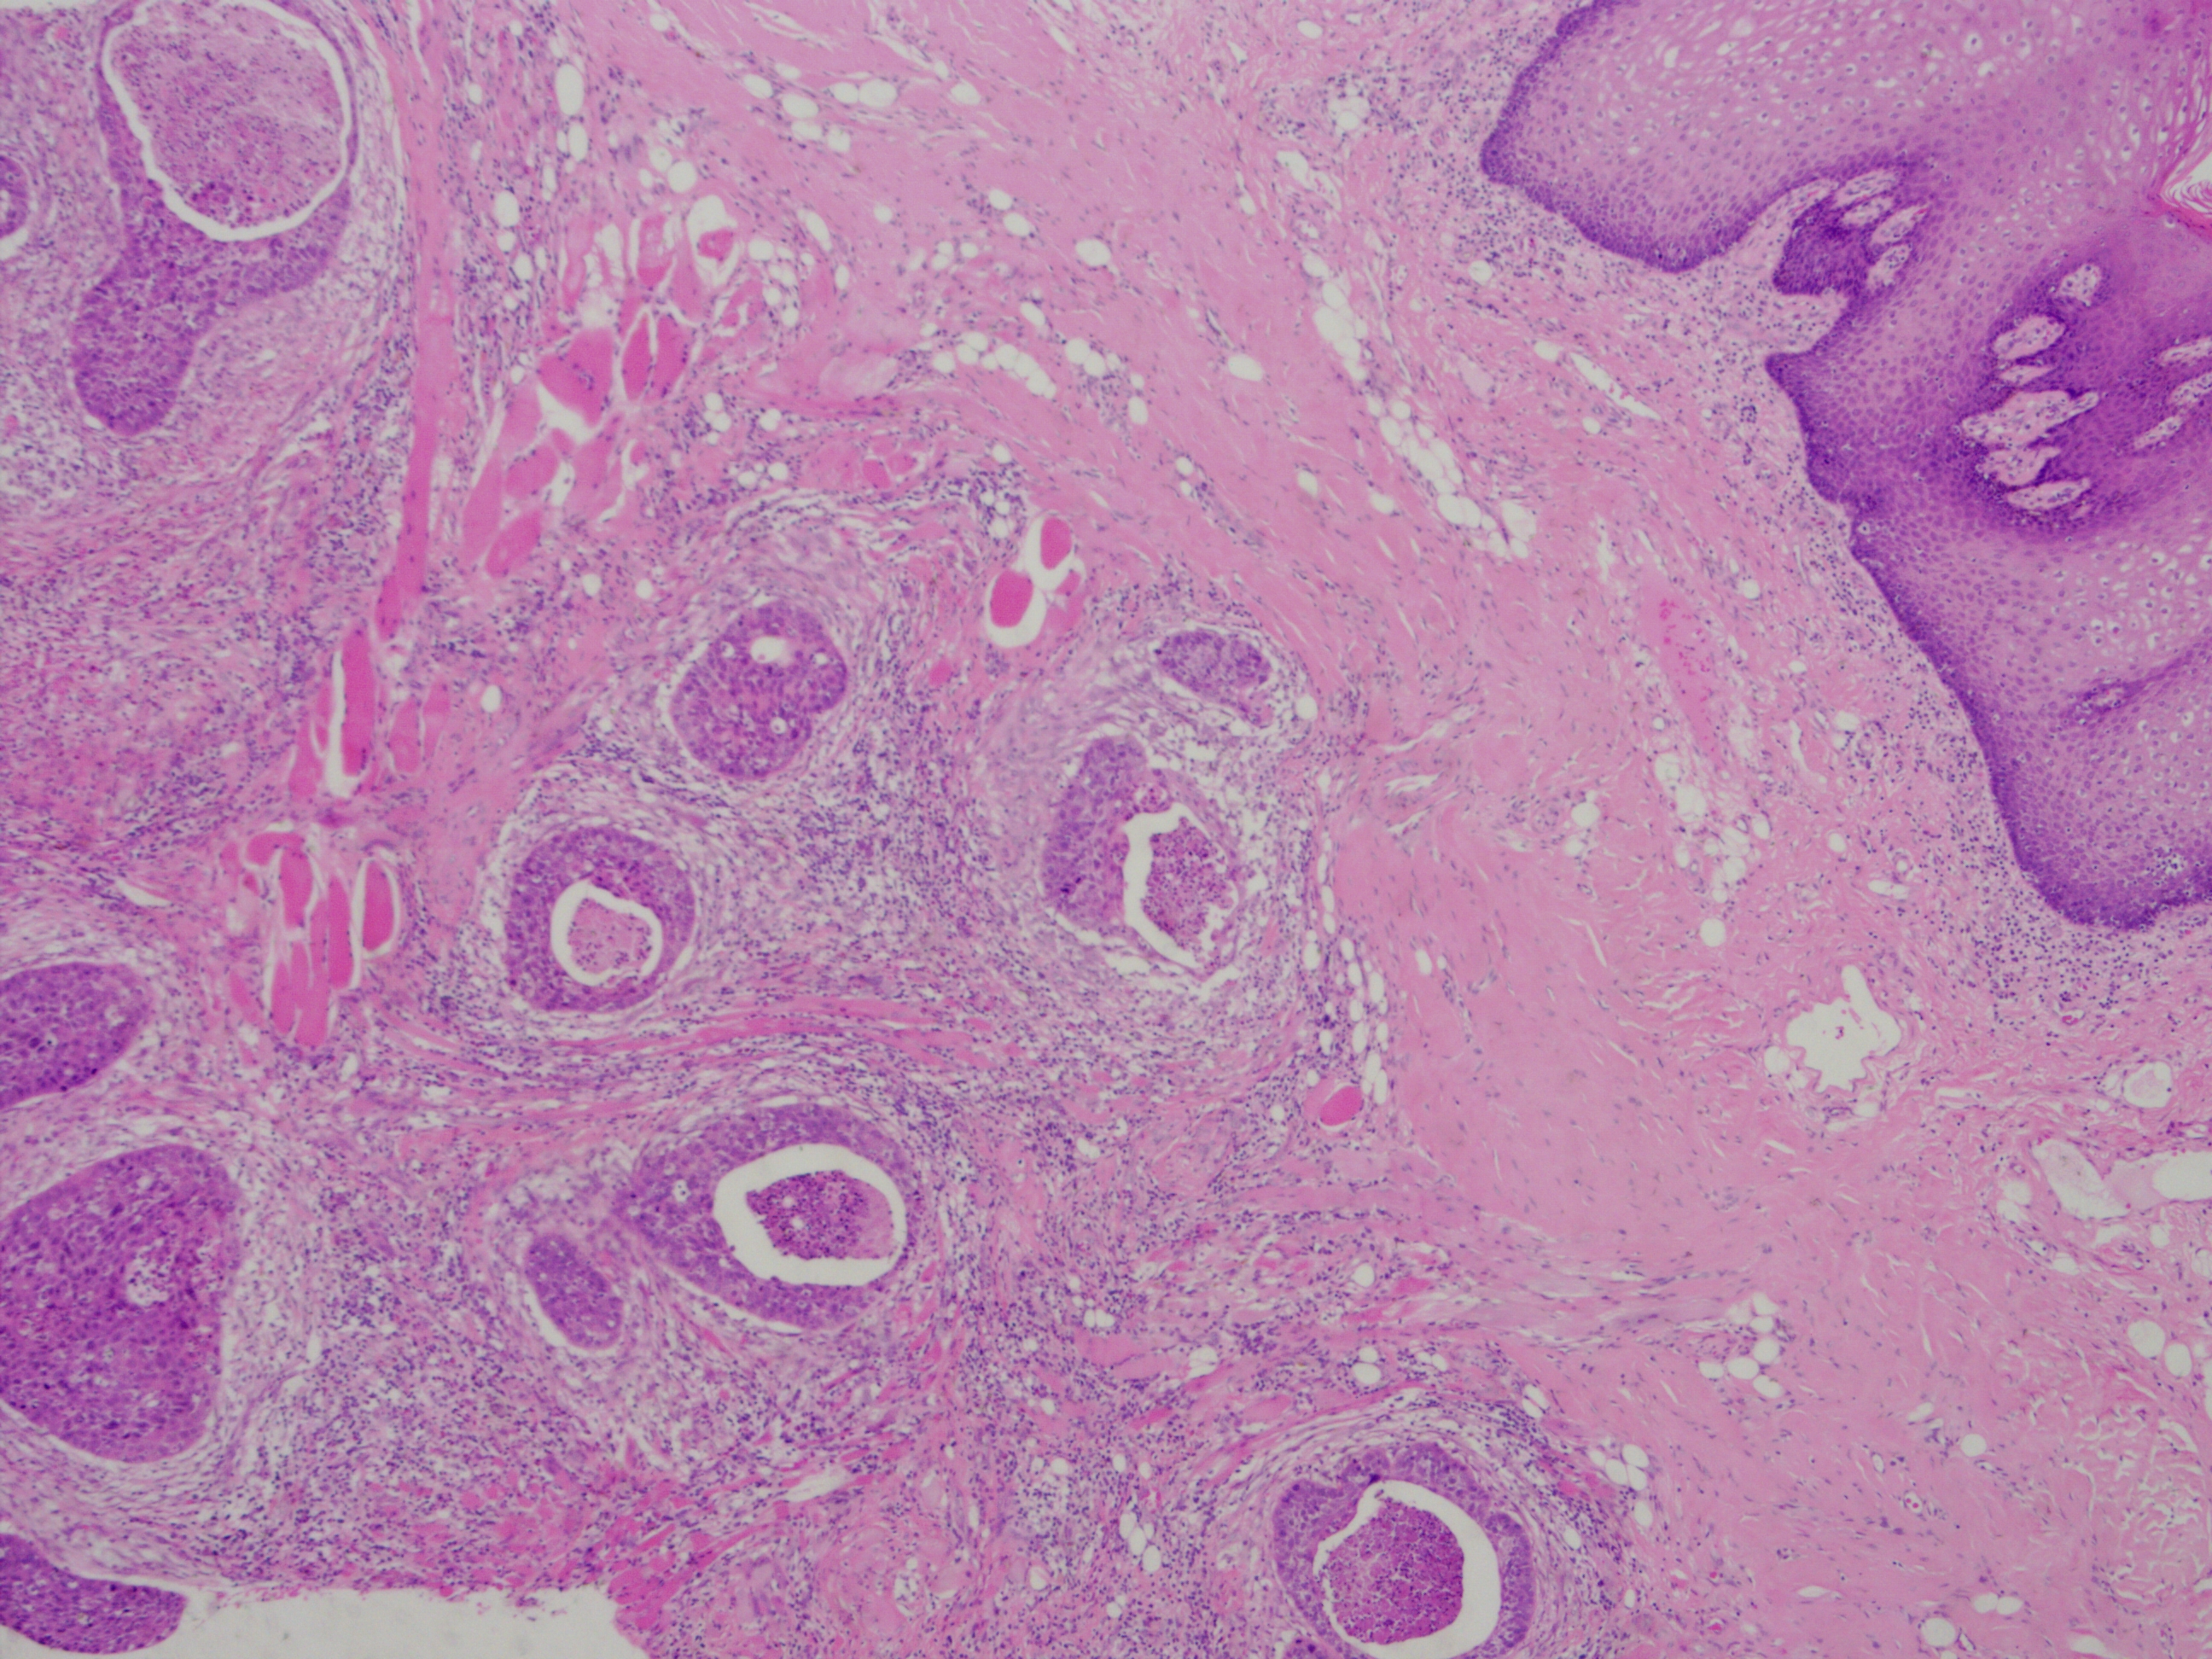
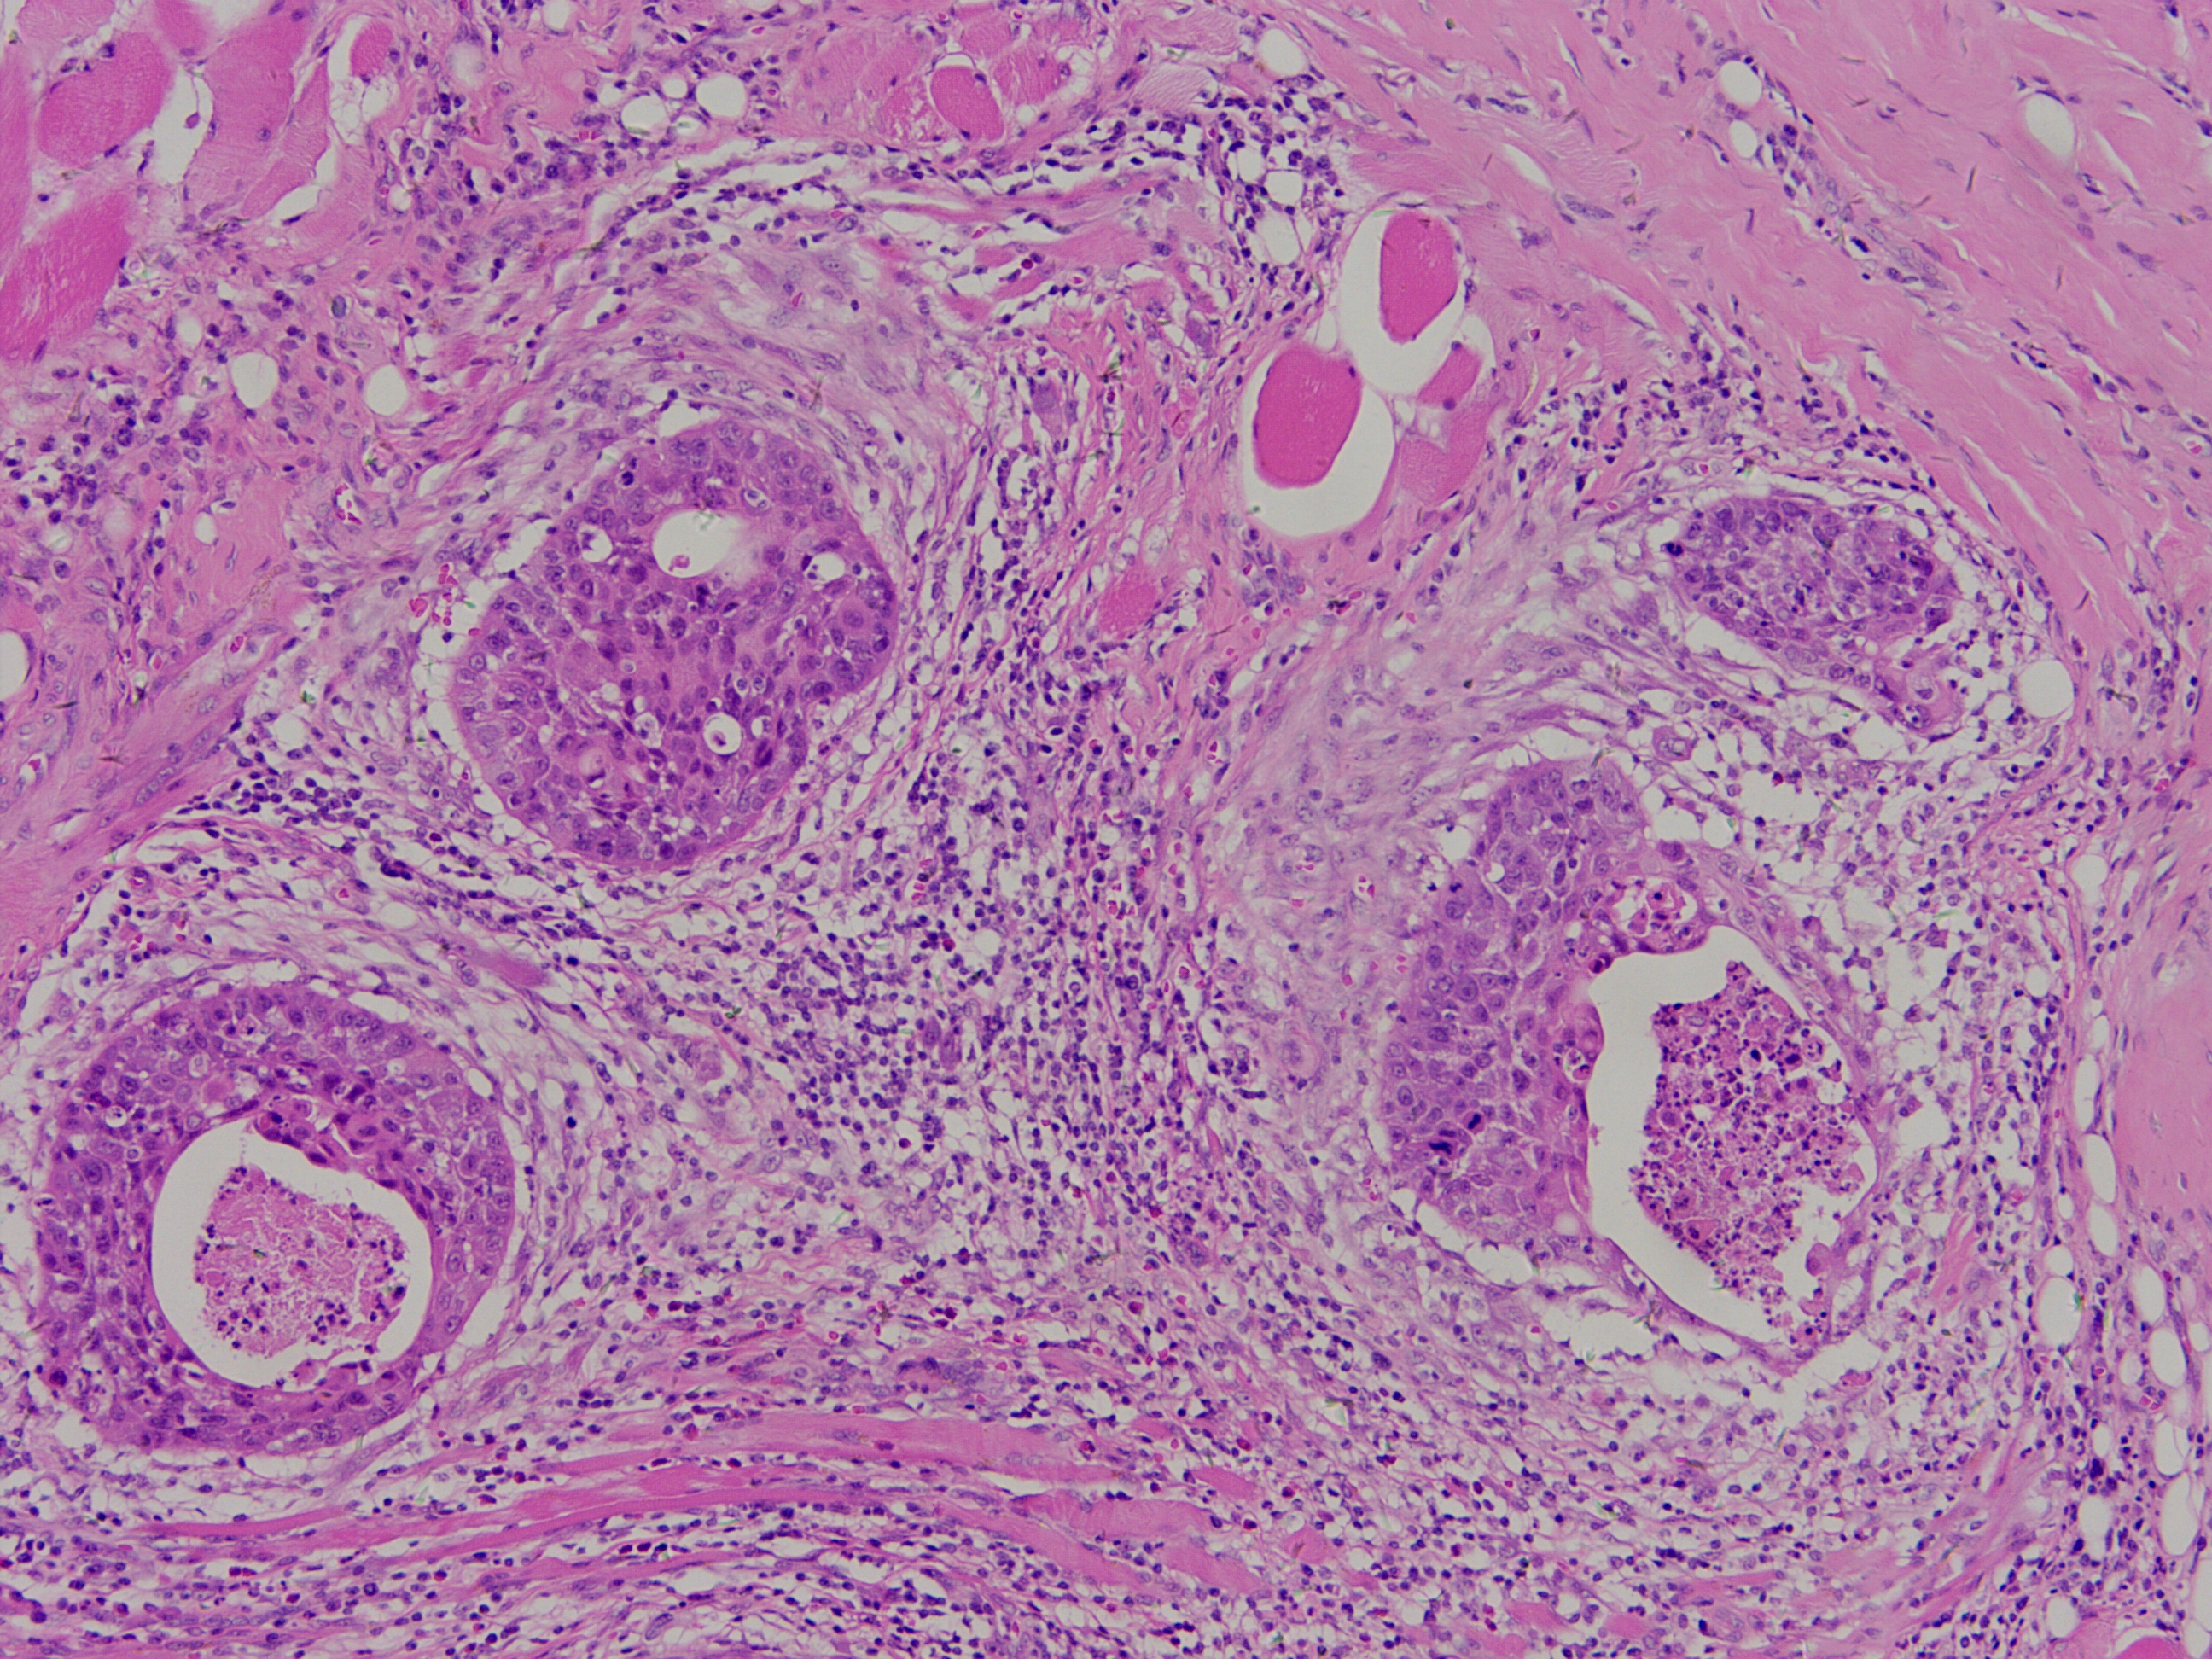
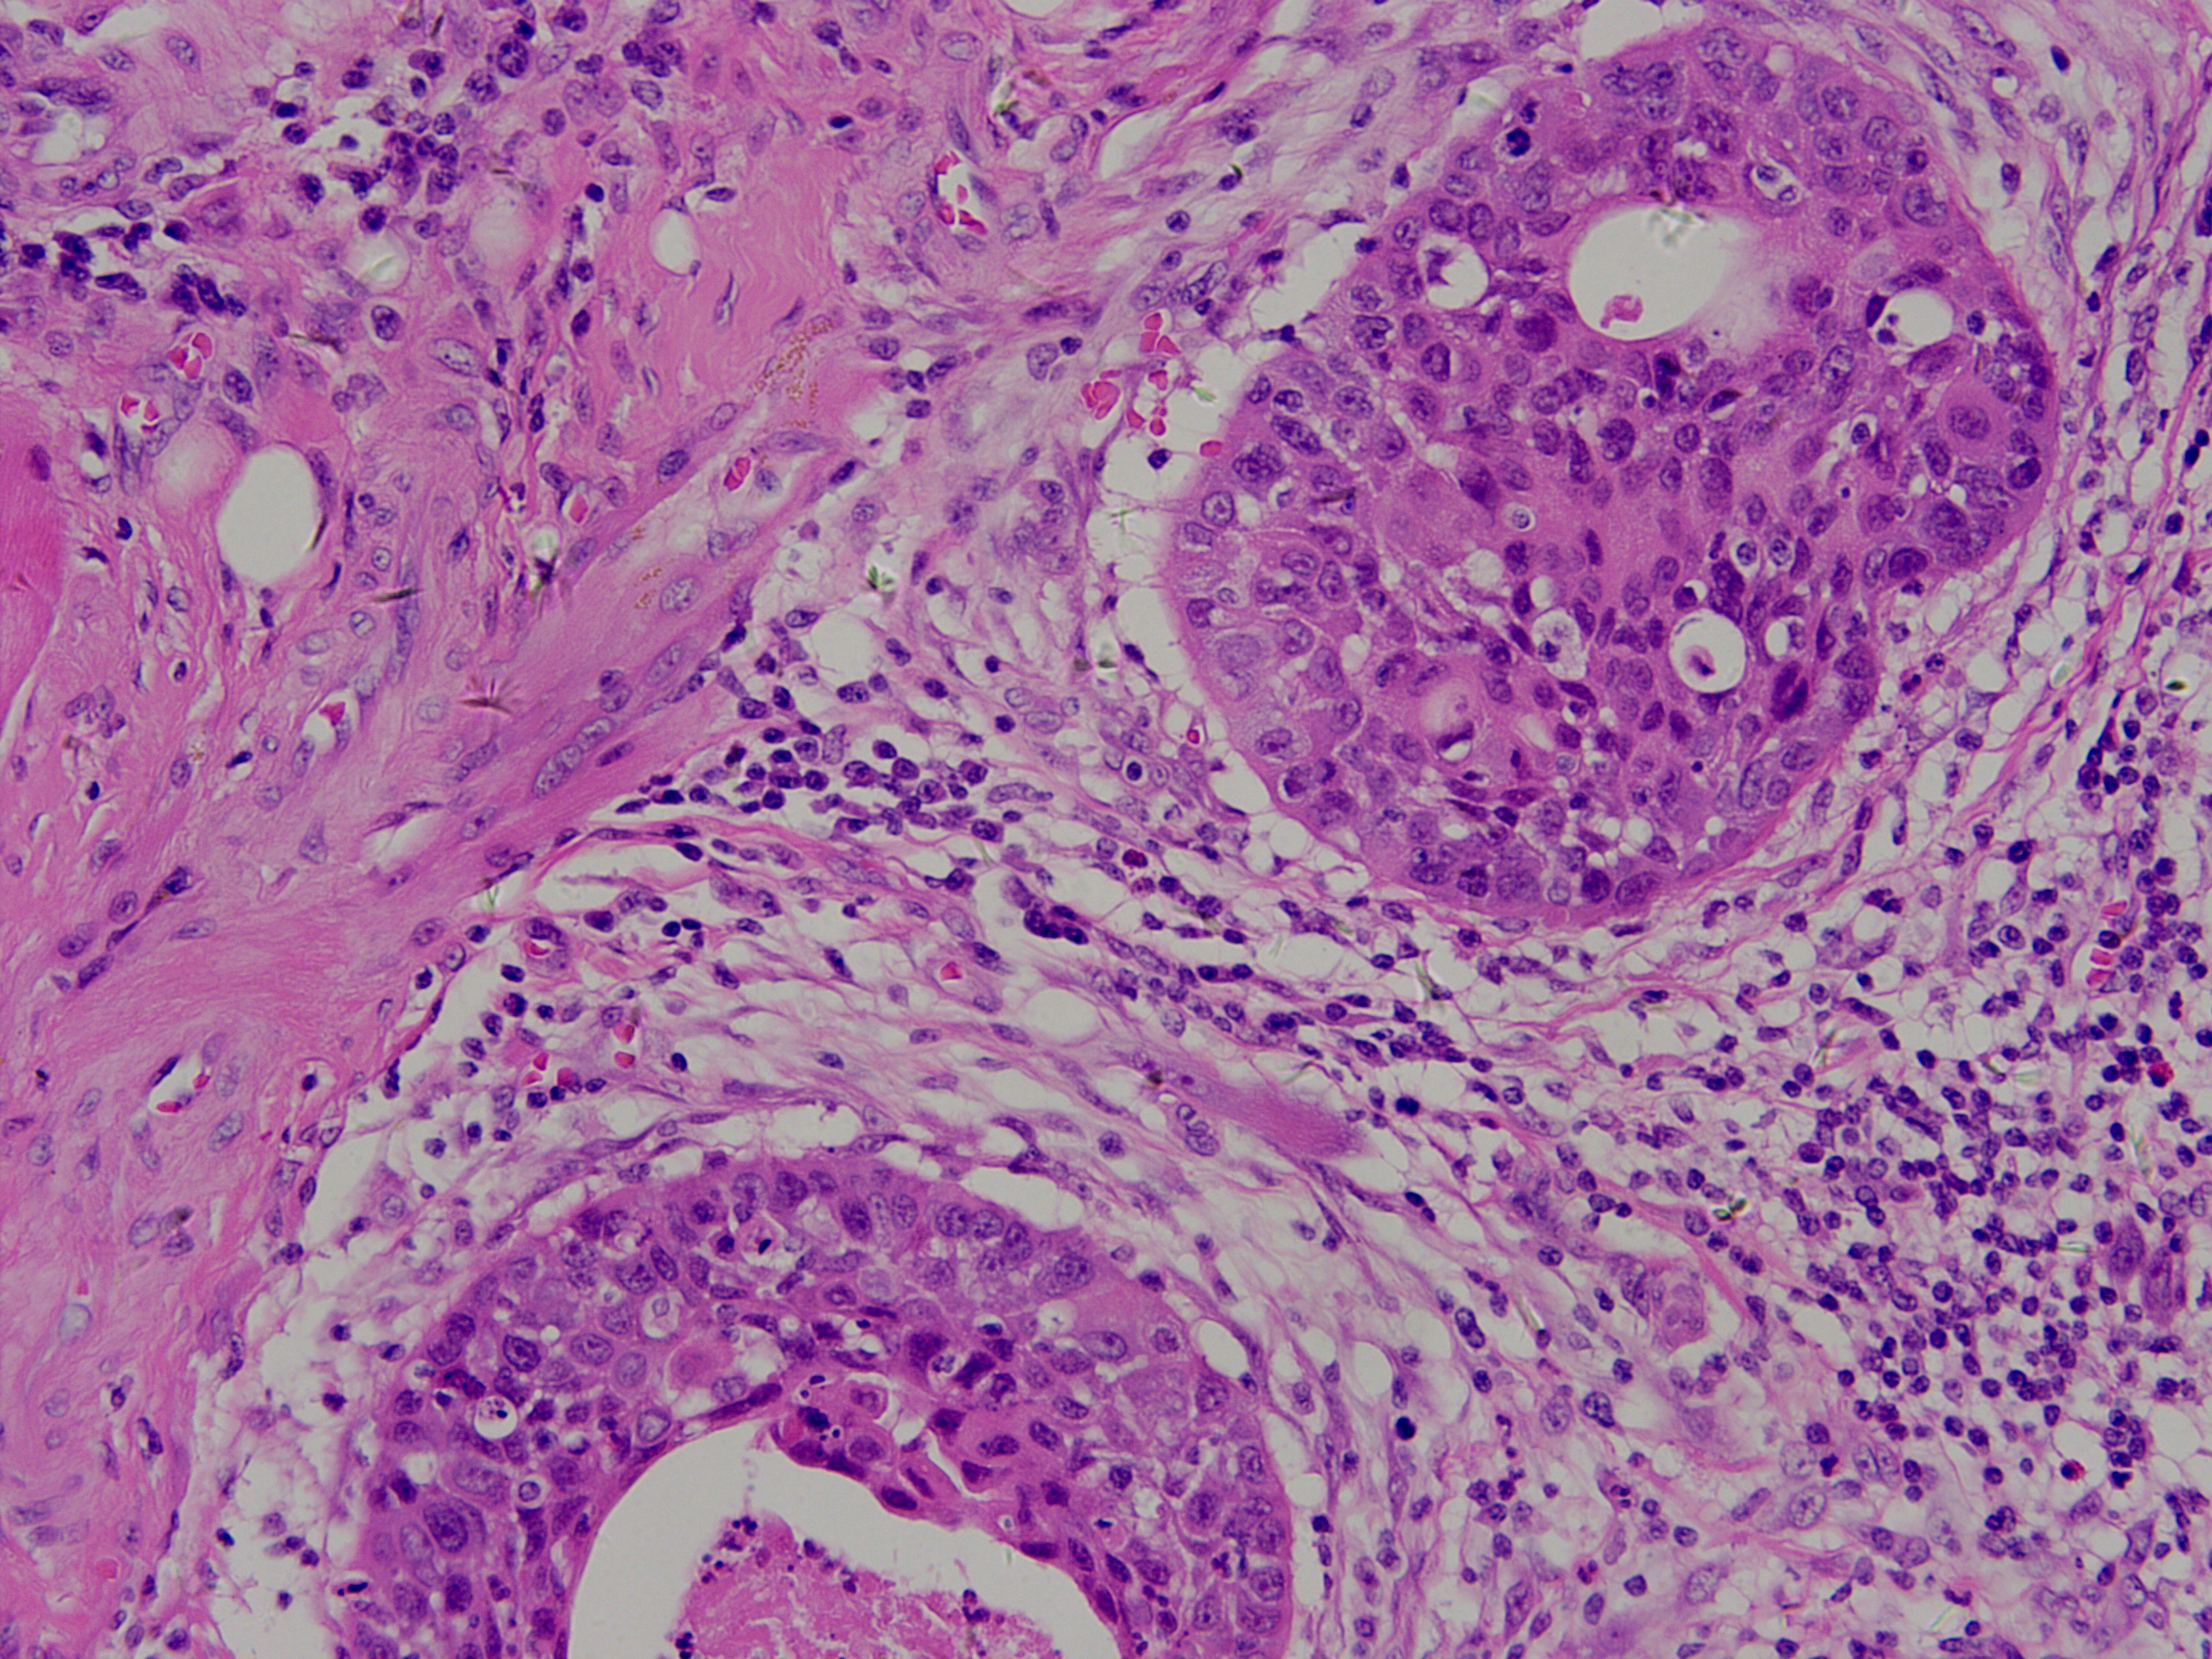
Hematoxylin and eosin section from the tongue, with the tumor photographed through the microscope at original magnifications of x40, x100 and x200, in that order.
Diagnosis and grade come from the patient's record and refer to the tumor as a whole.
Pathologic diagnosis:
Oral squamous cell carcinoma, moderately differentiated.